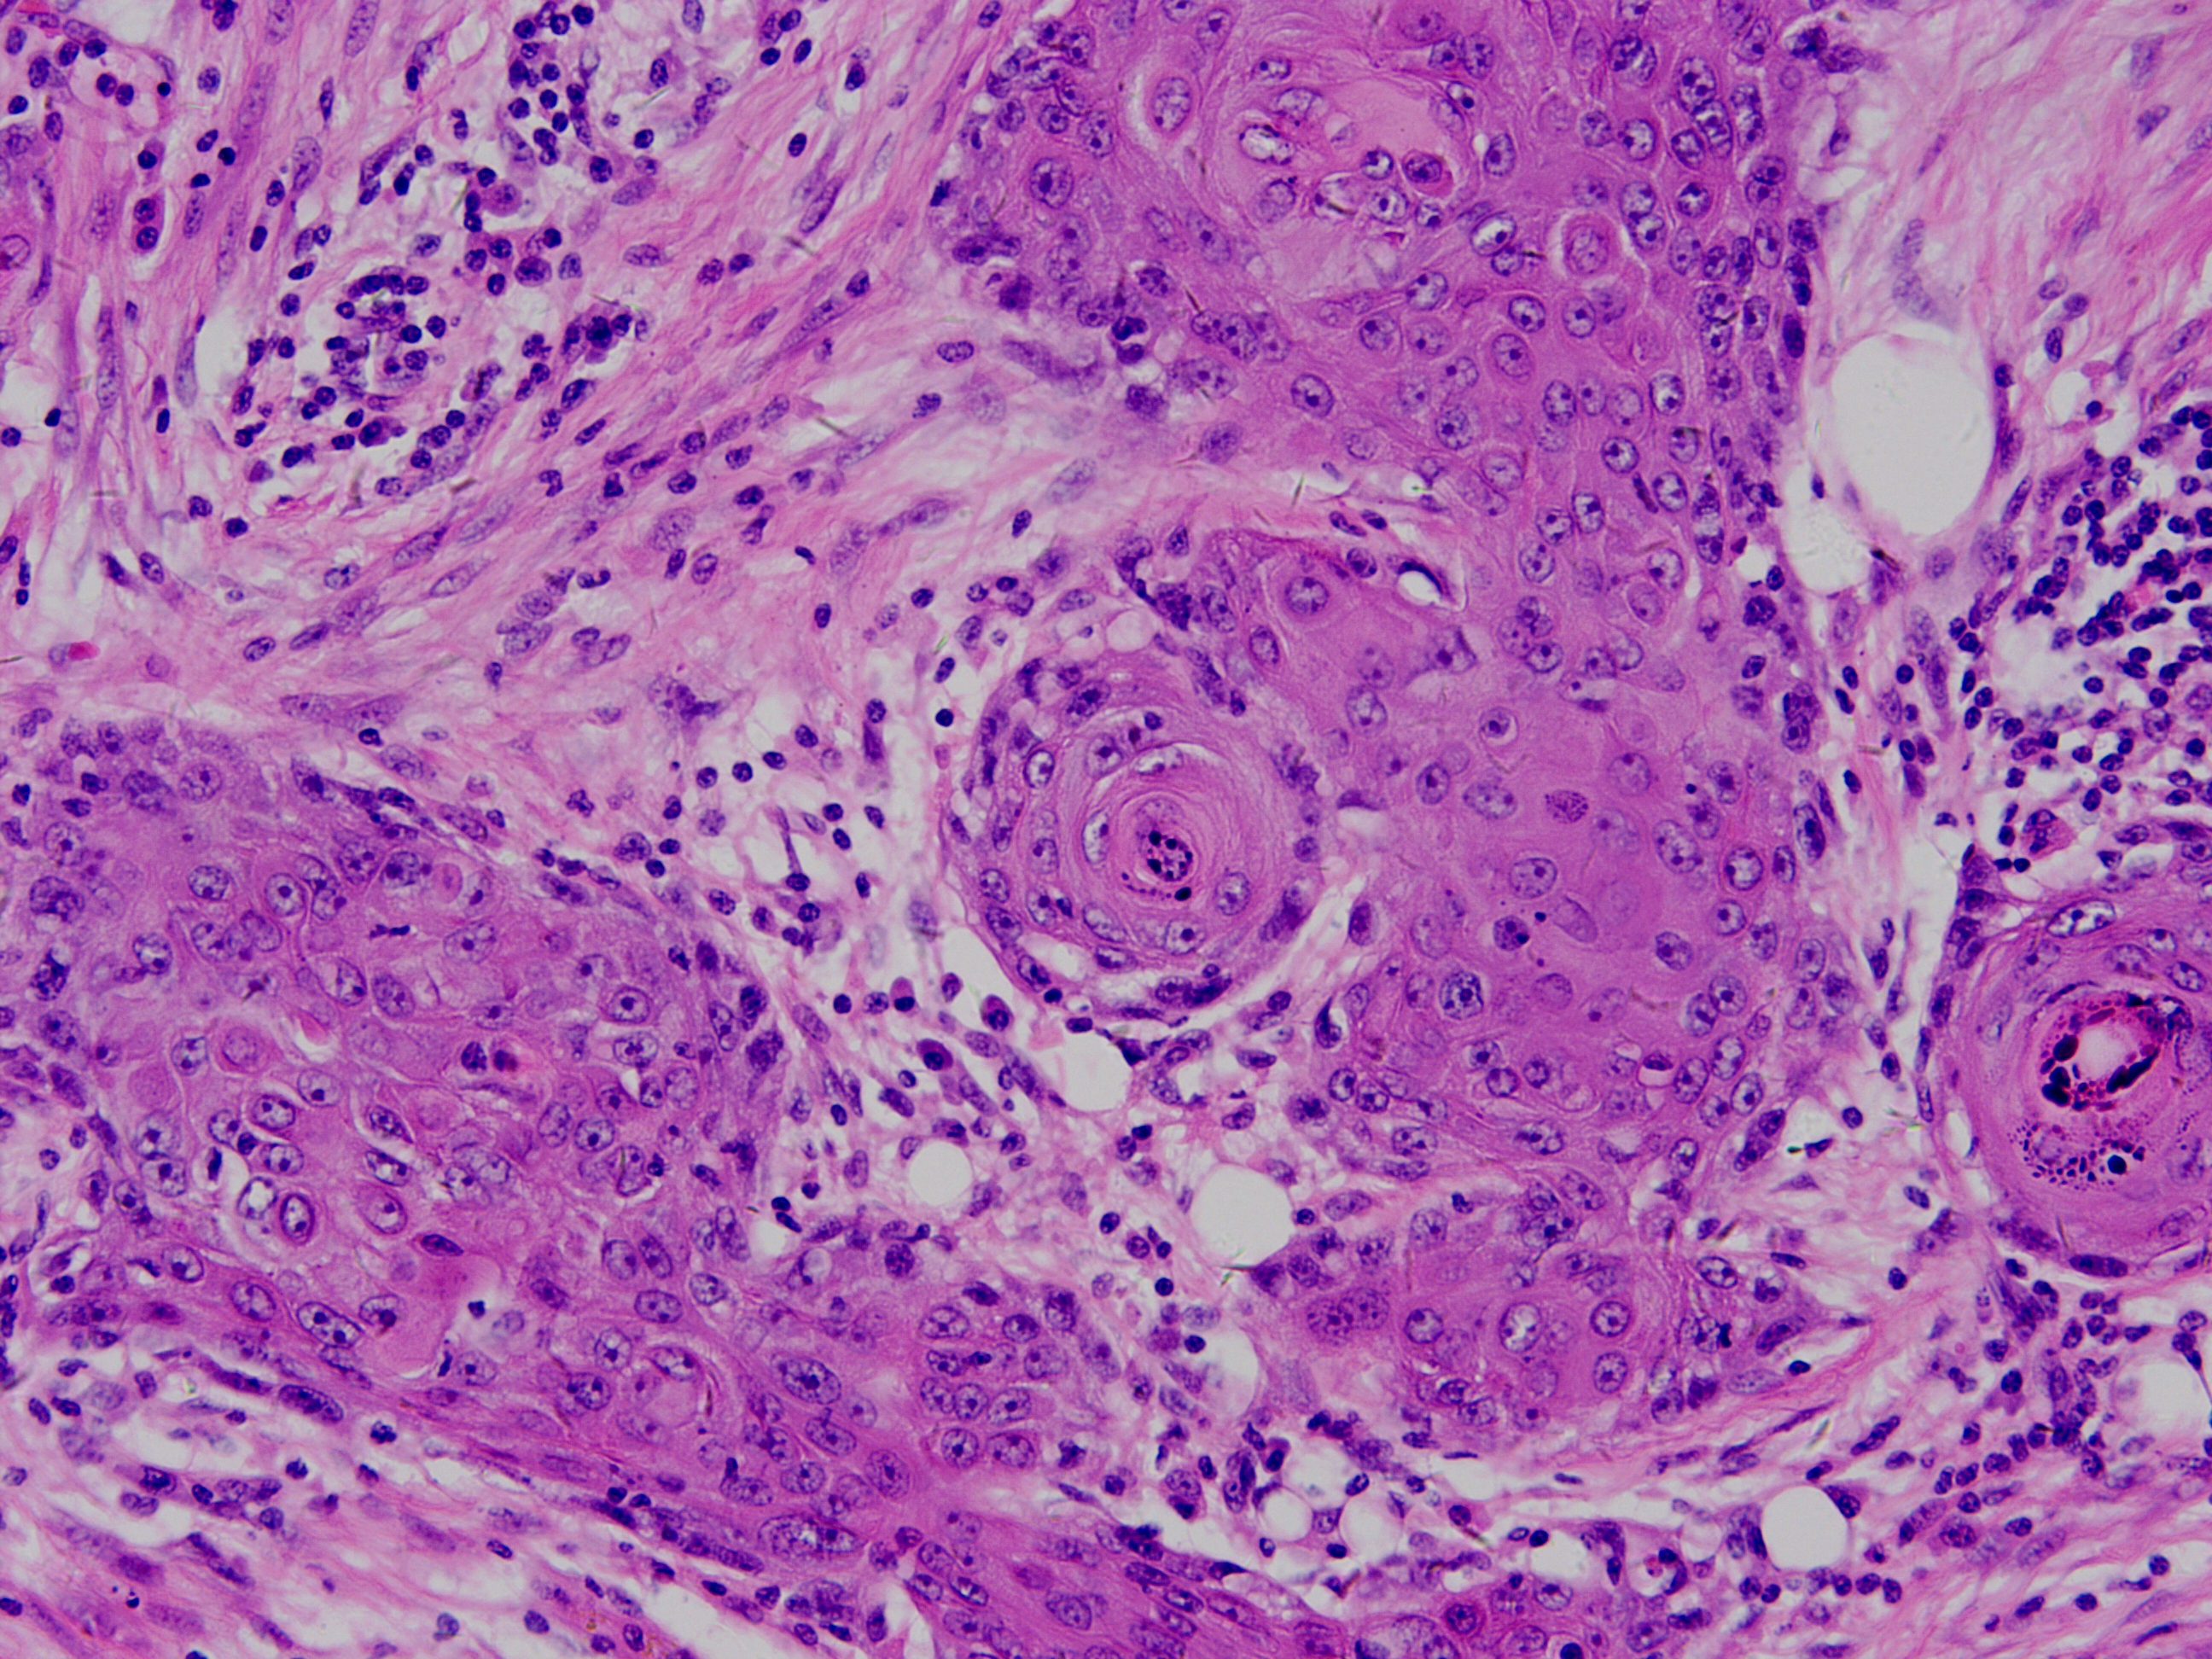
(H&E, original magnification x200)
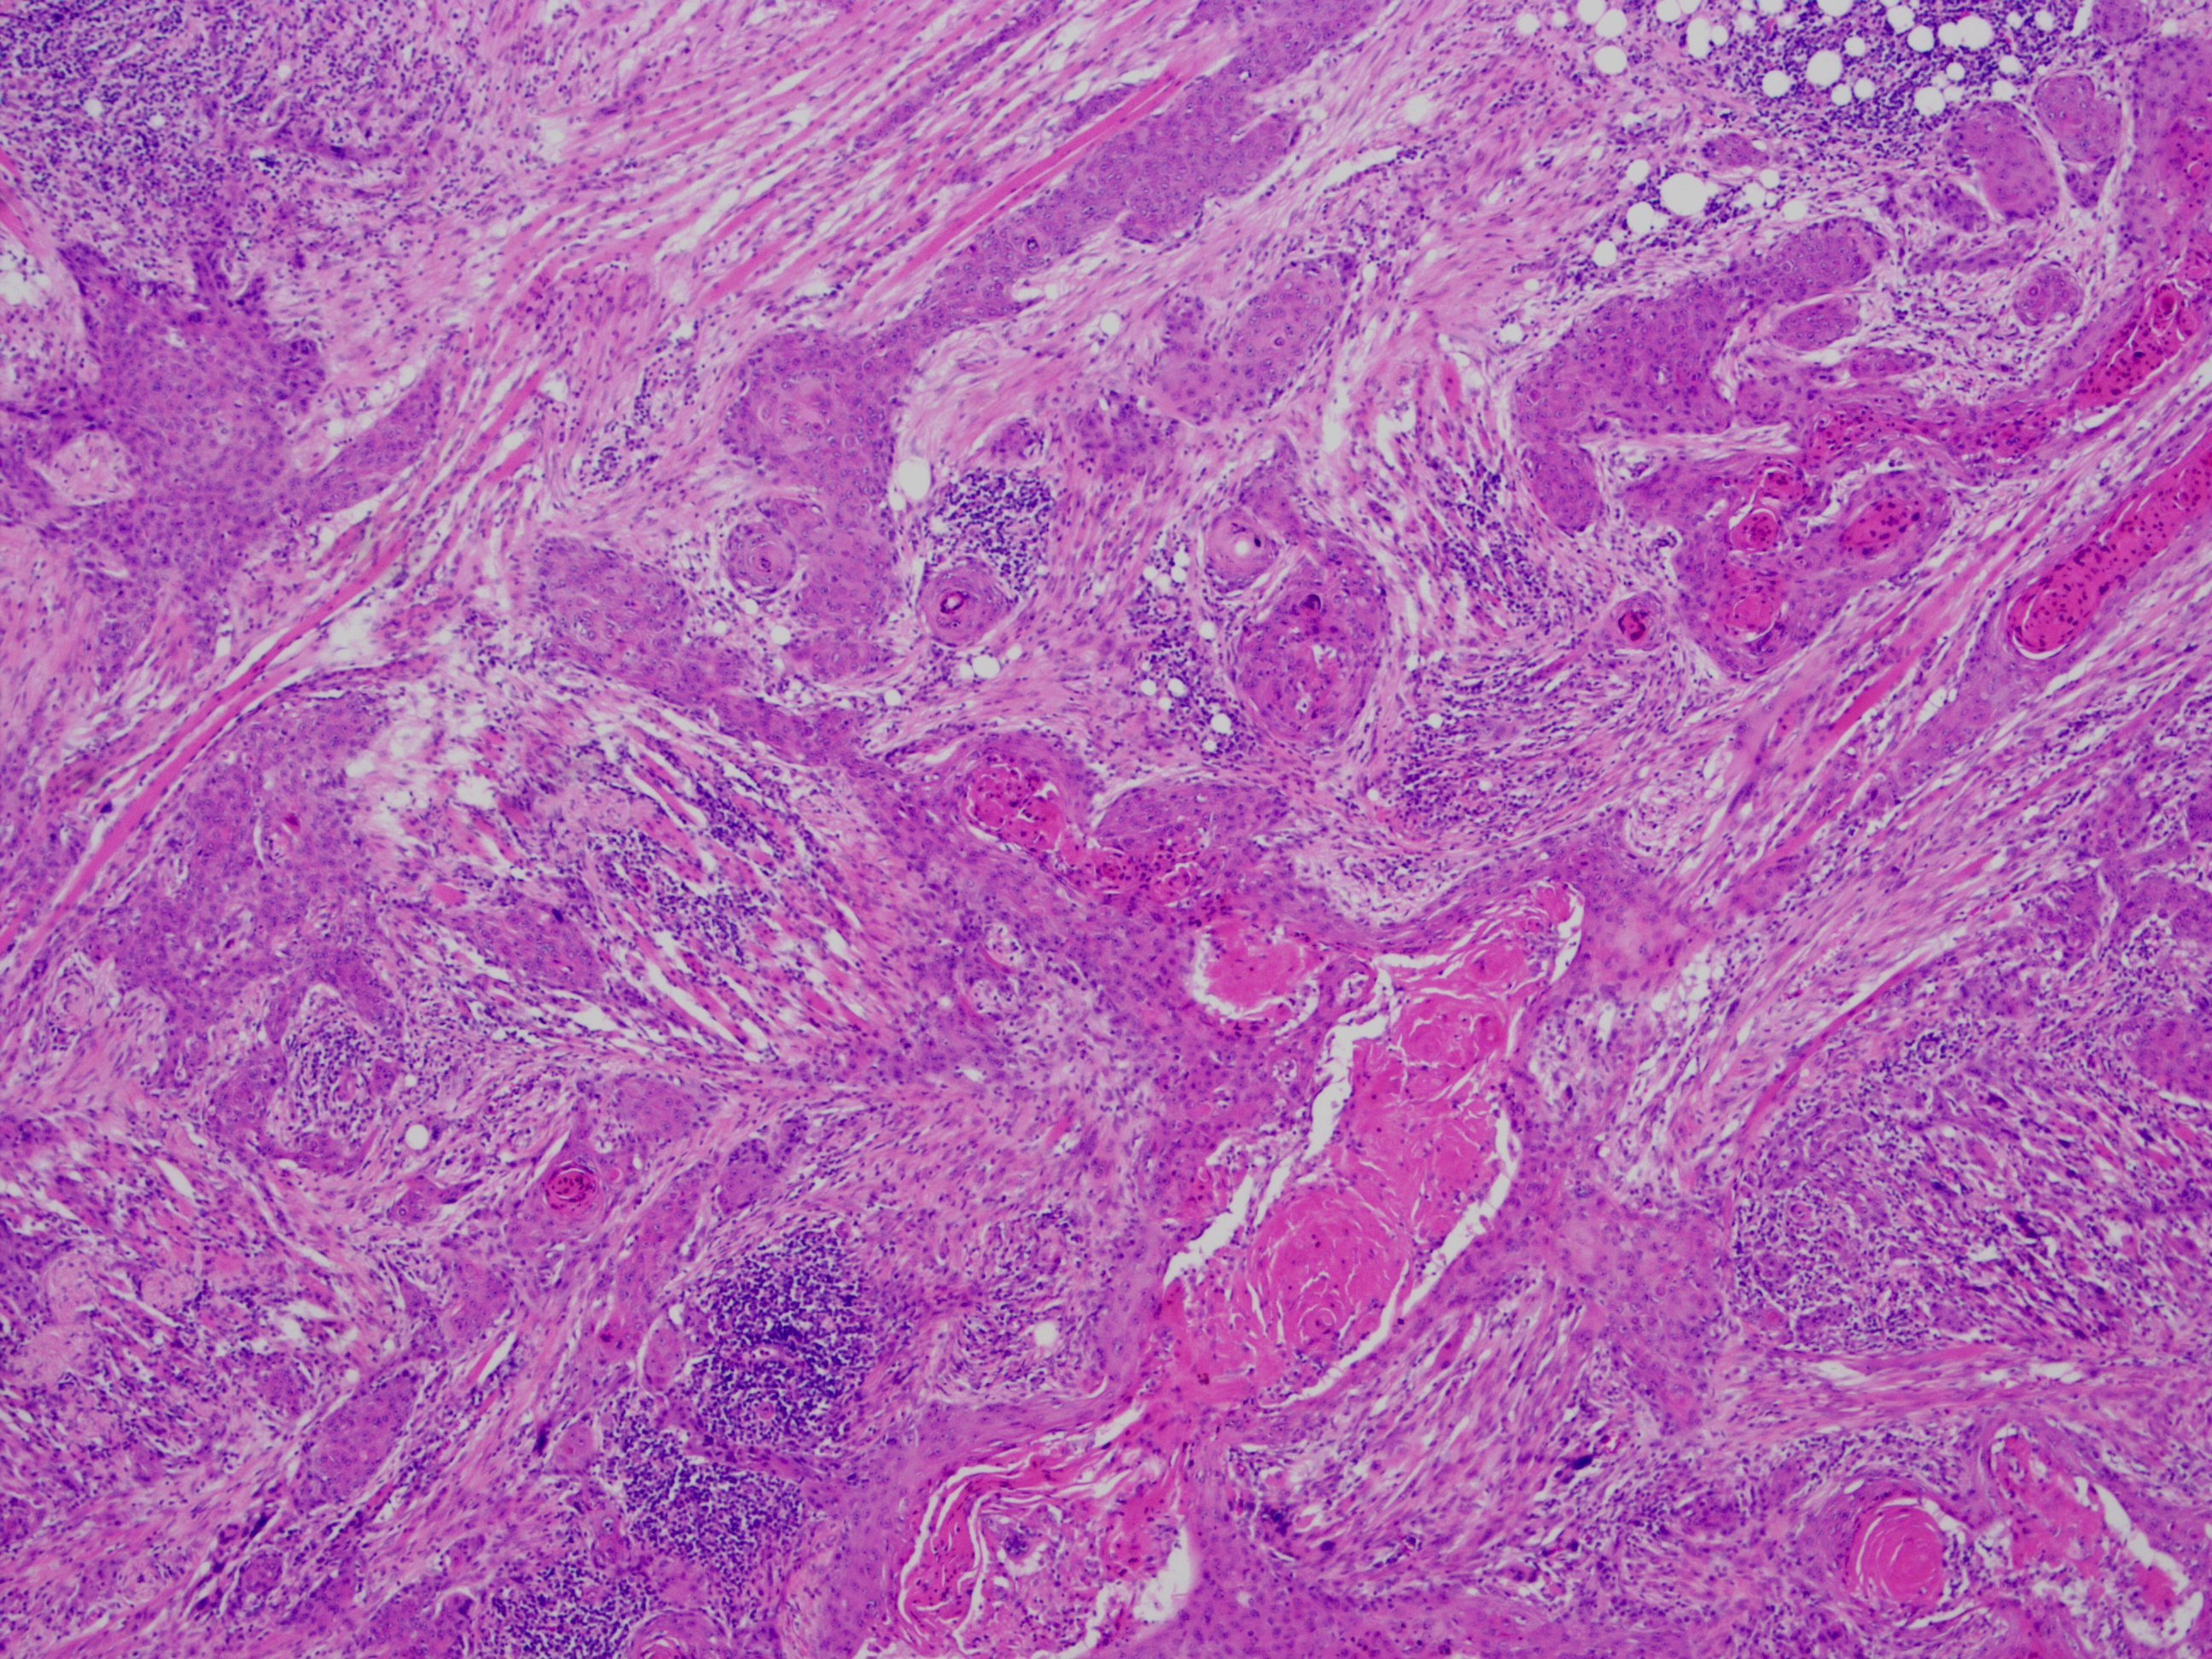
(H&E, original magnification x40)
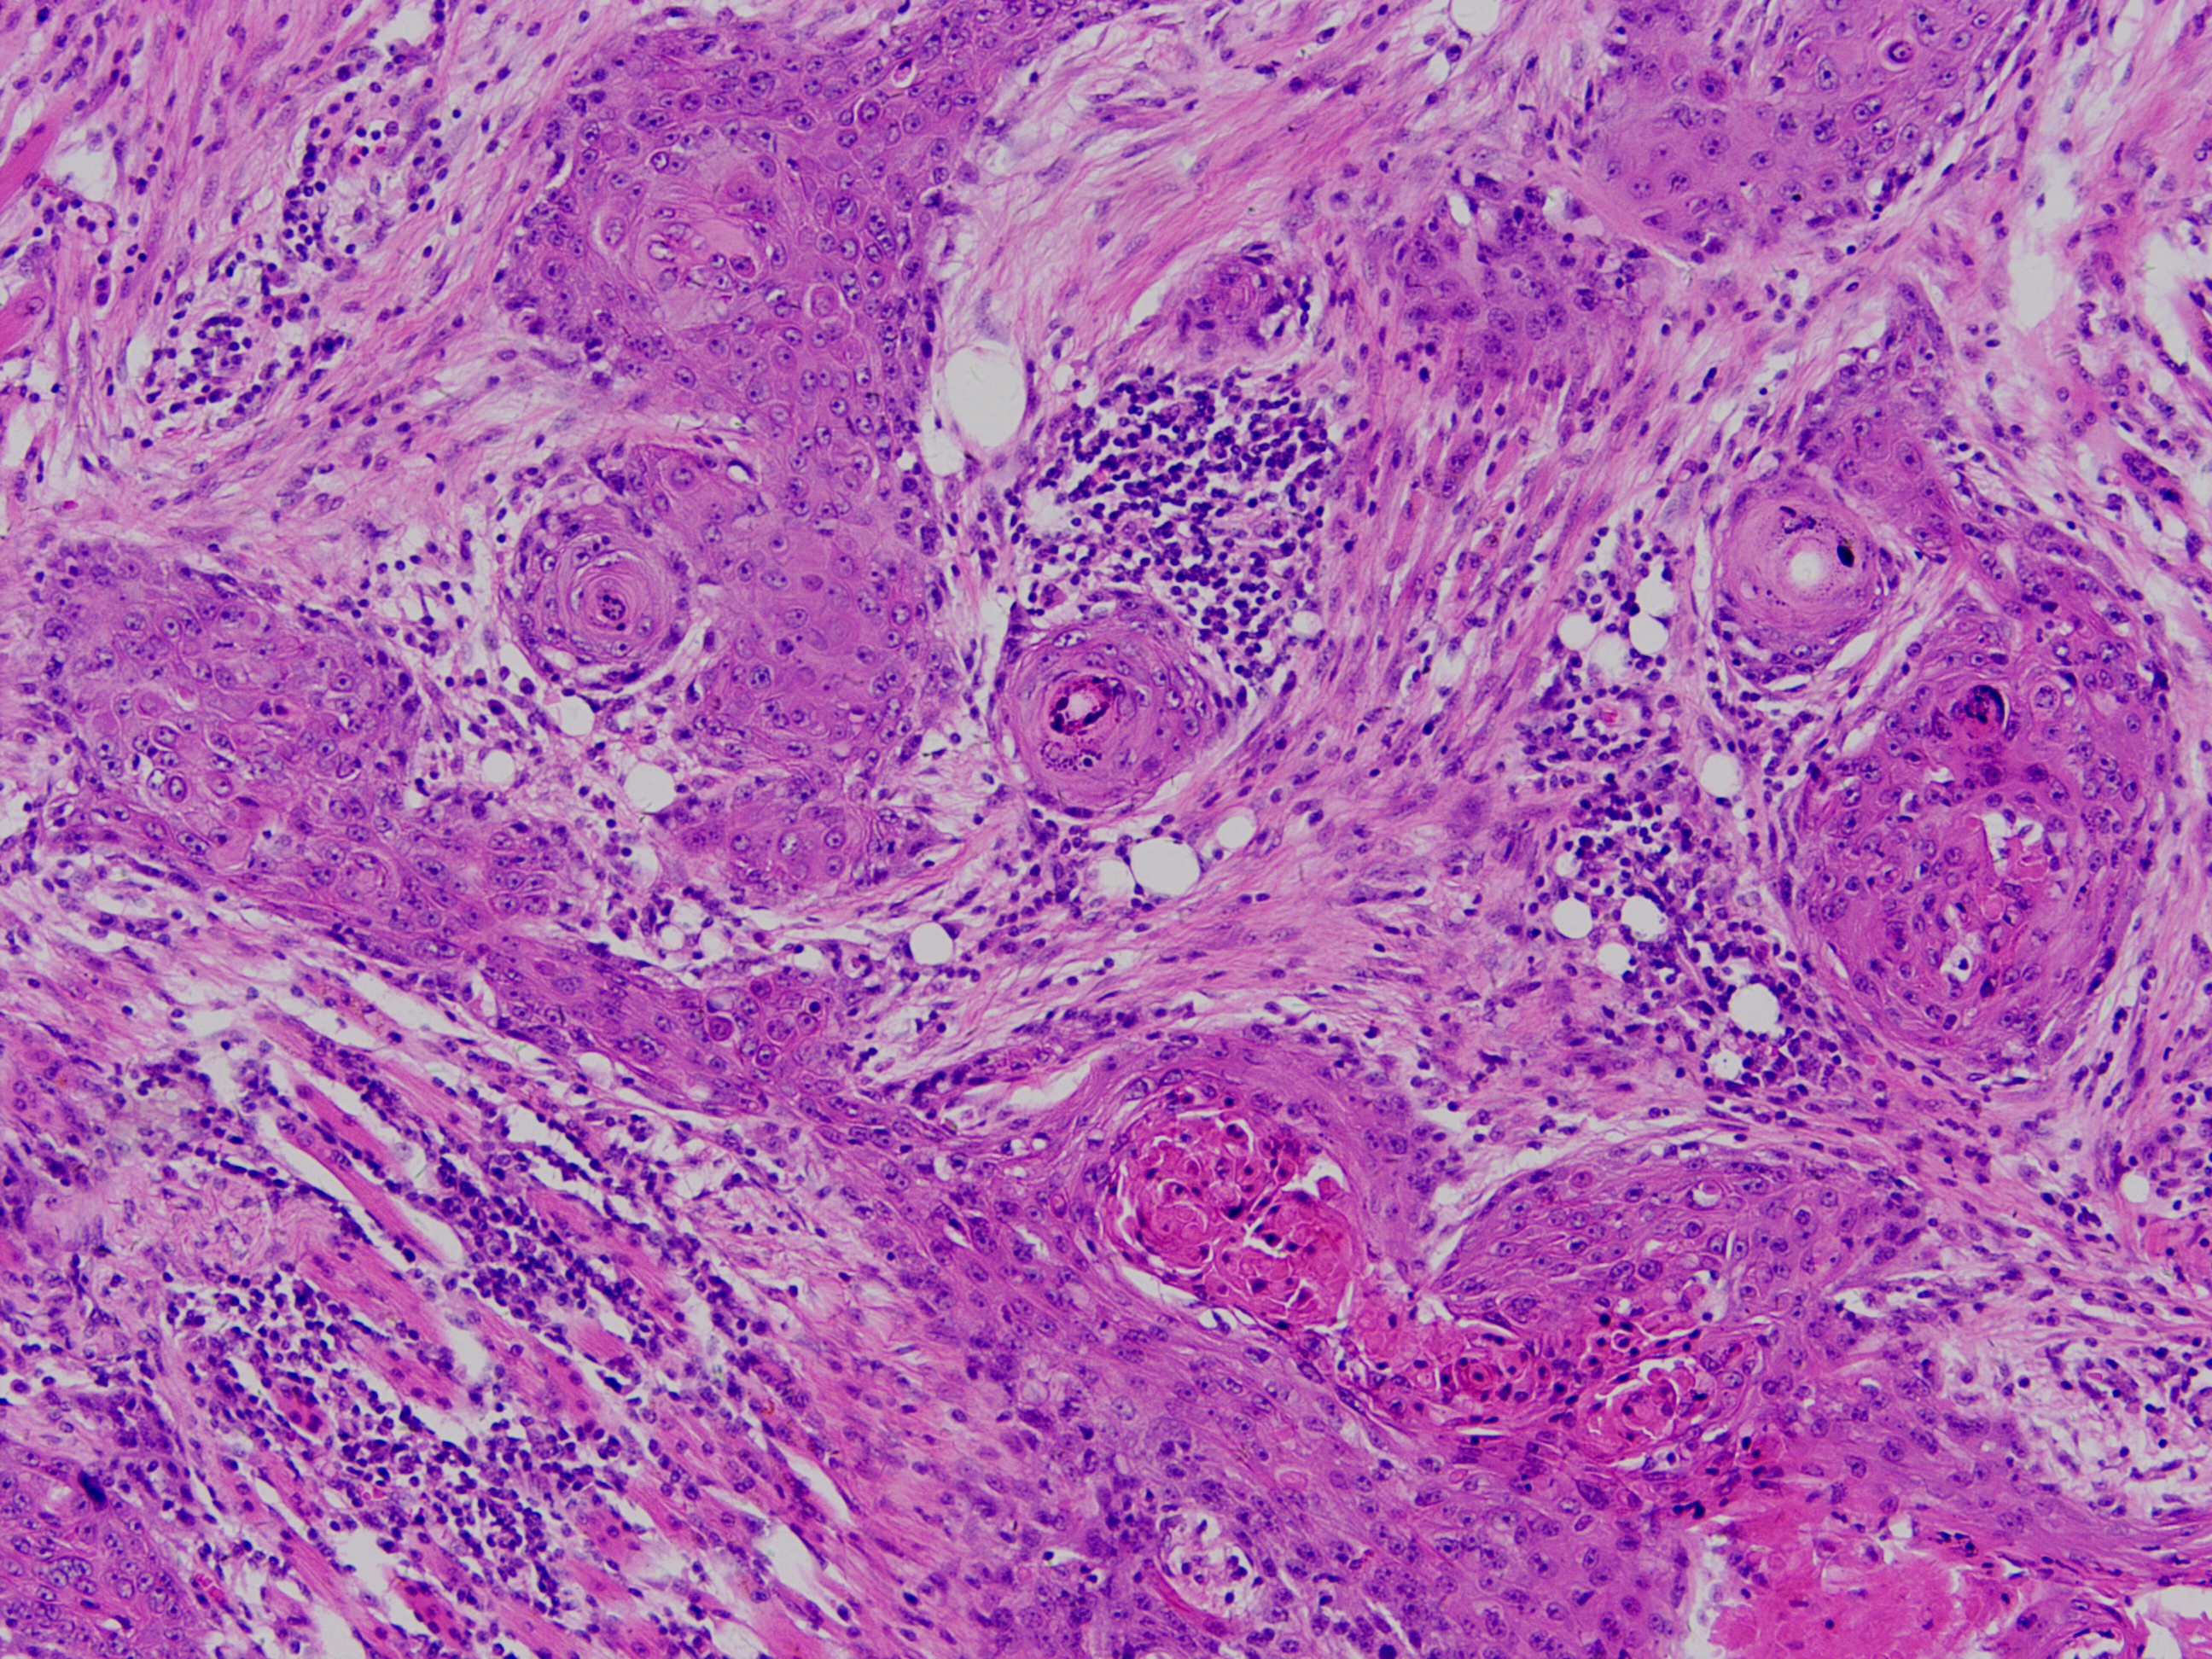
(H&E, original magnification x100)
Paraffin section from the tongue, H&E: three views of one area from the center of the lesion.
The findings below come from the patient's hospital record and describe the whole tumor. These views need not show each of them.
The tumor was diagnosed as oral squamous cell carcinoma, moderately differentiated. The record notes lymph node metastasis. The record shows no intravascular tumor emboli or perineural invasion. The record gives the surgical margin as negative.